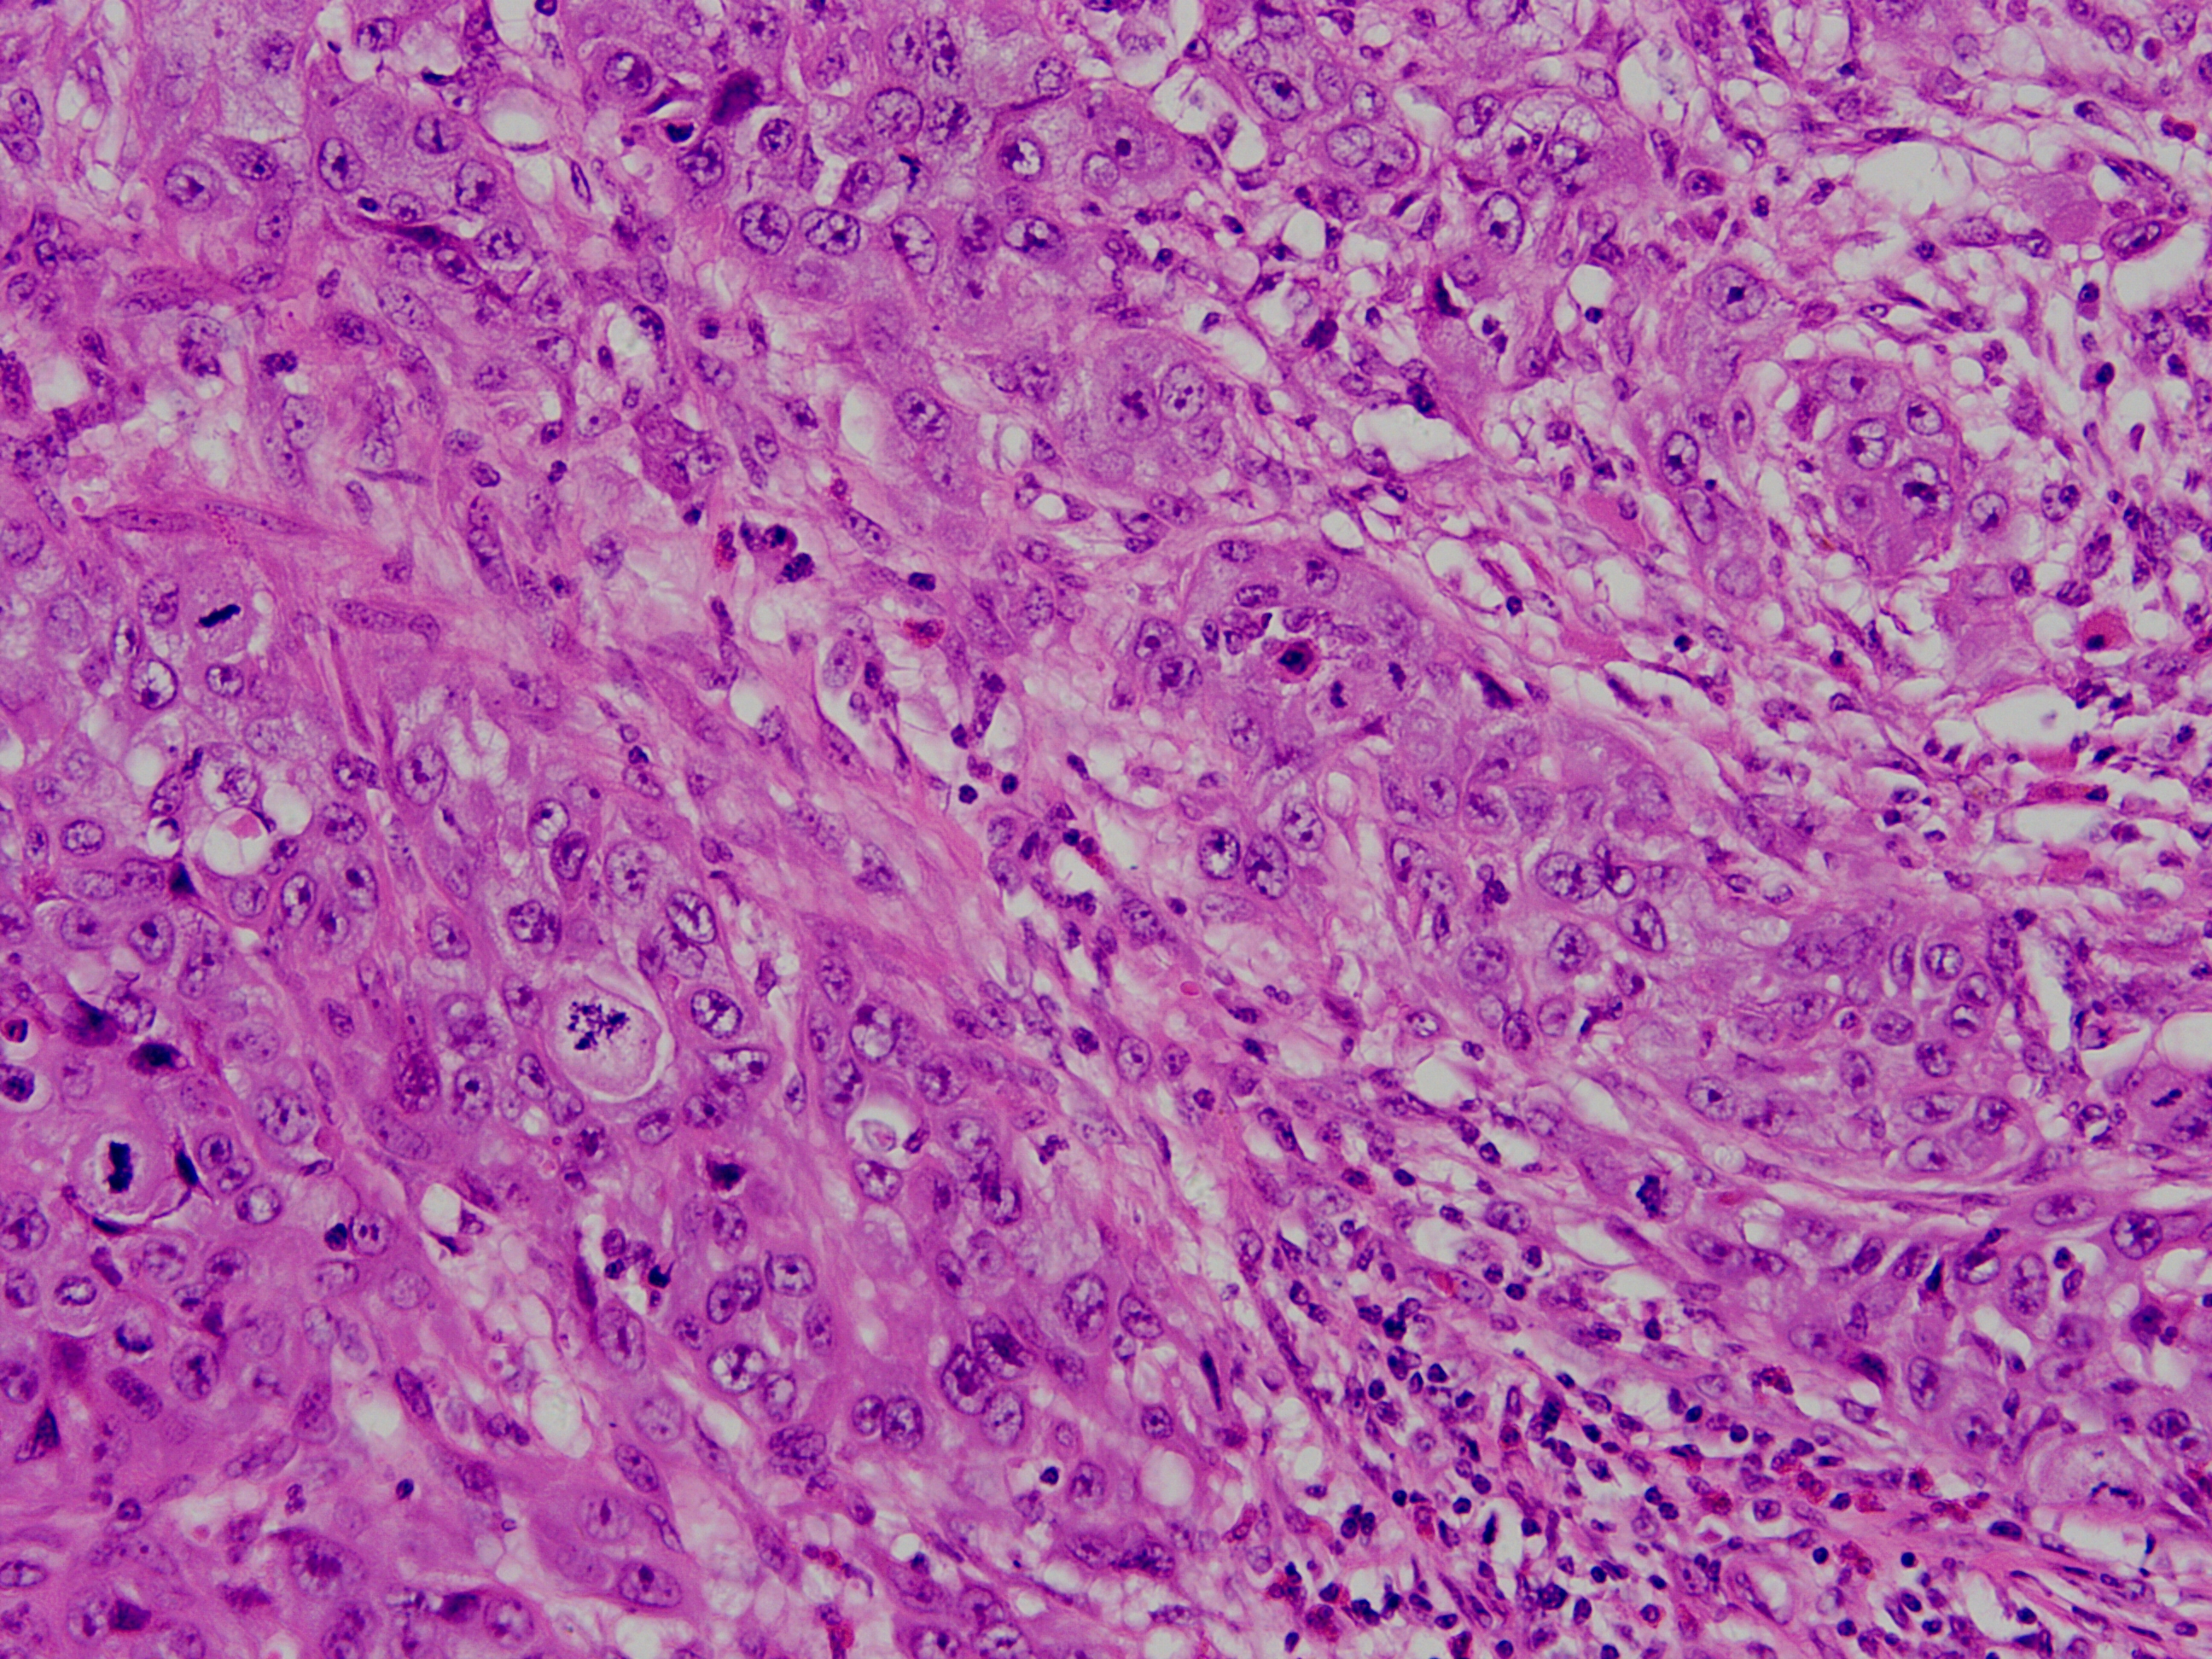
(H&E, total magnification 200×)
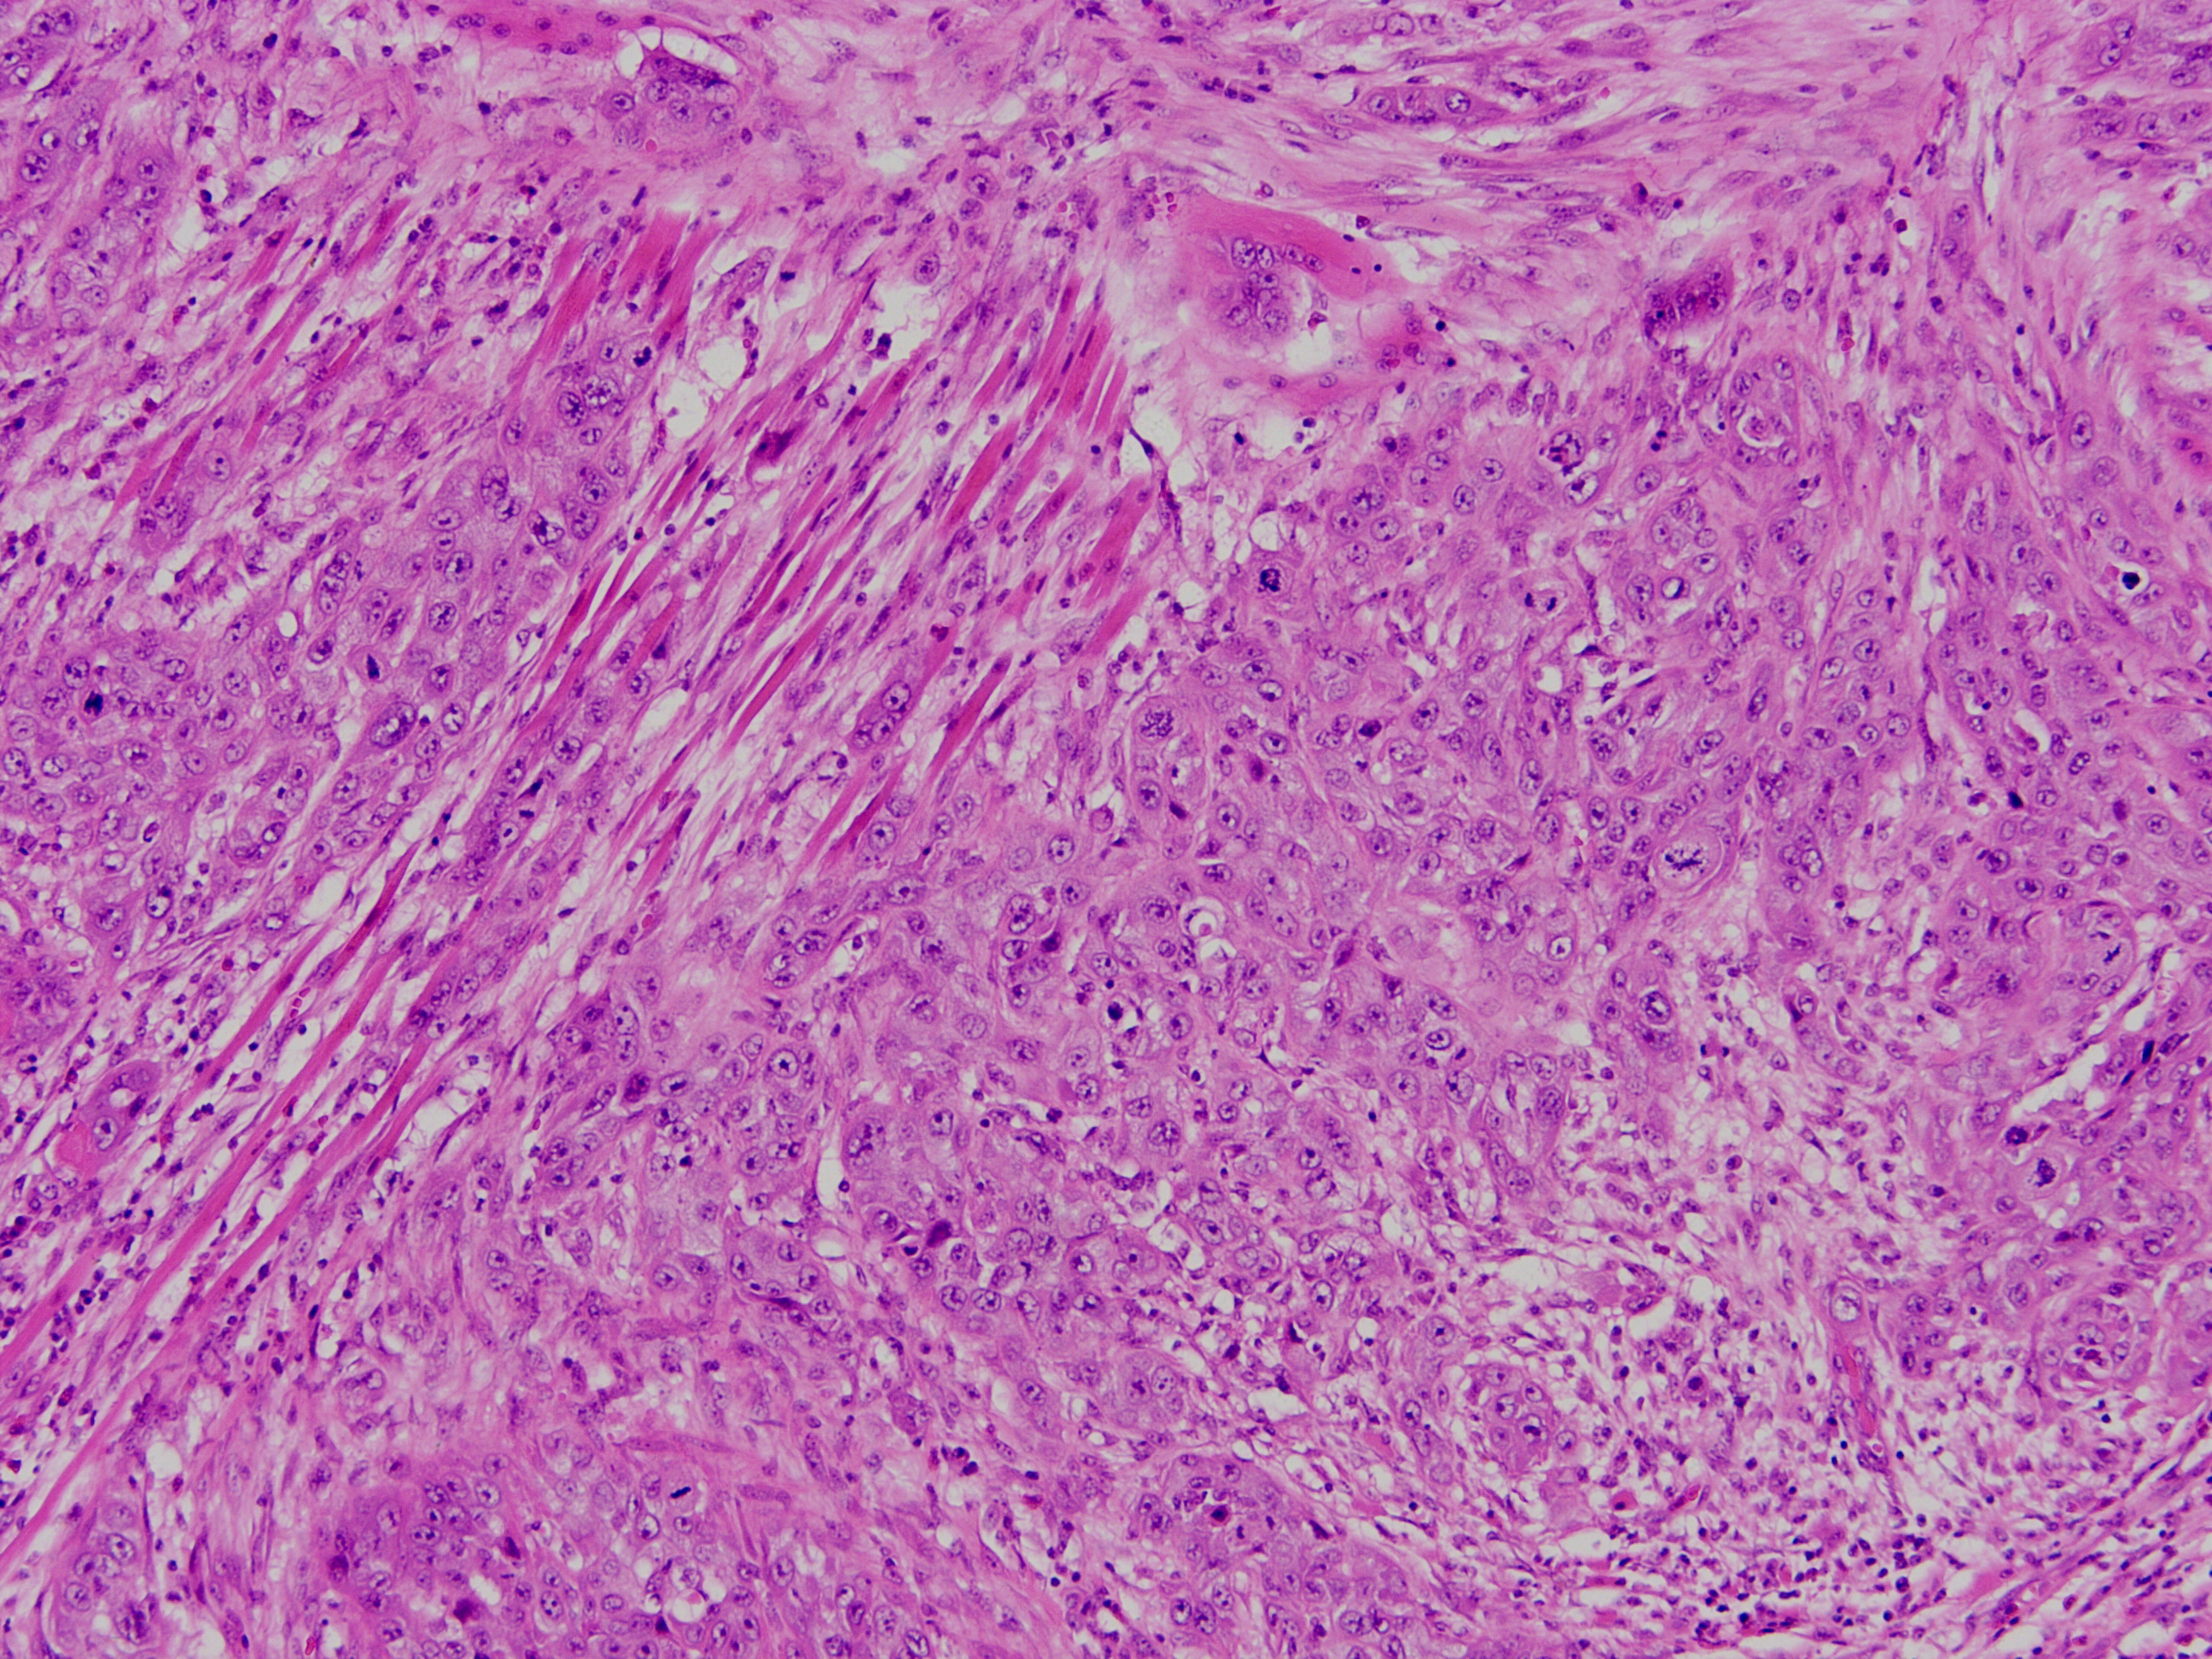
(H&E, total magnification 100×)
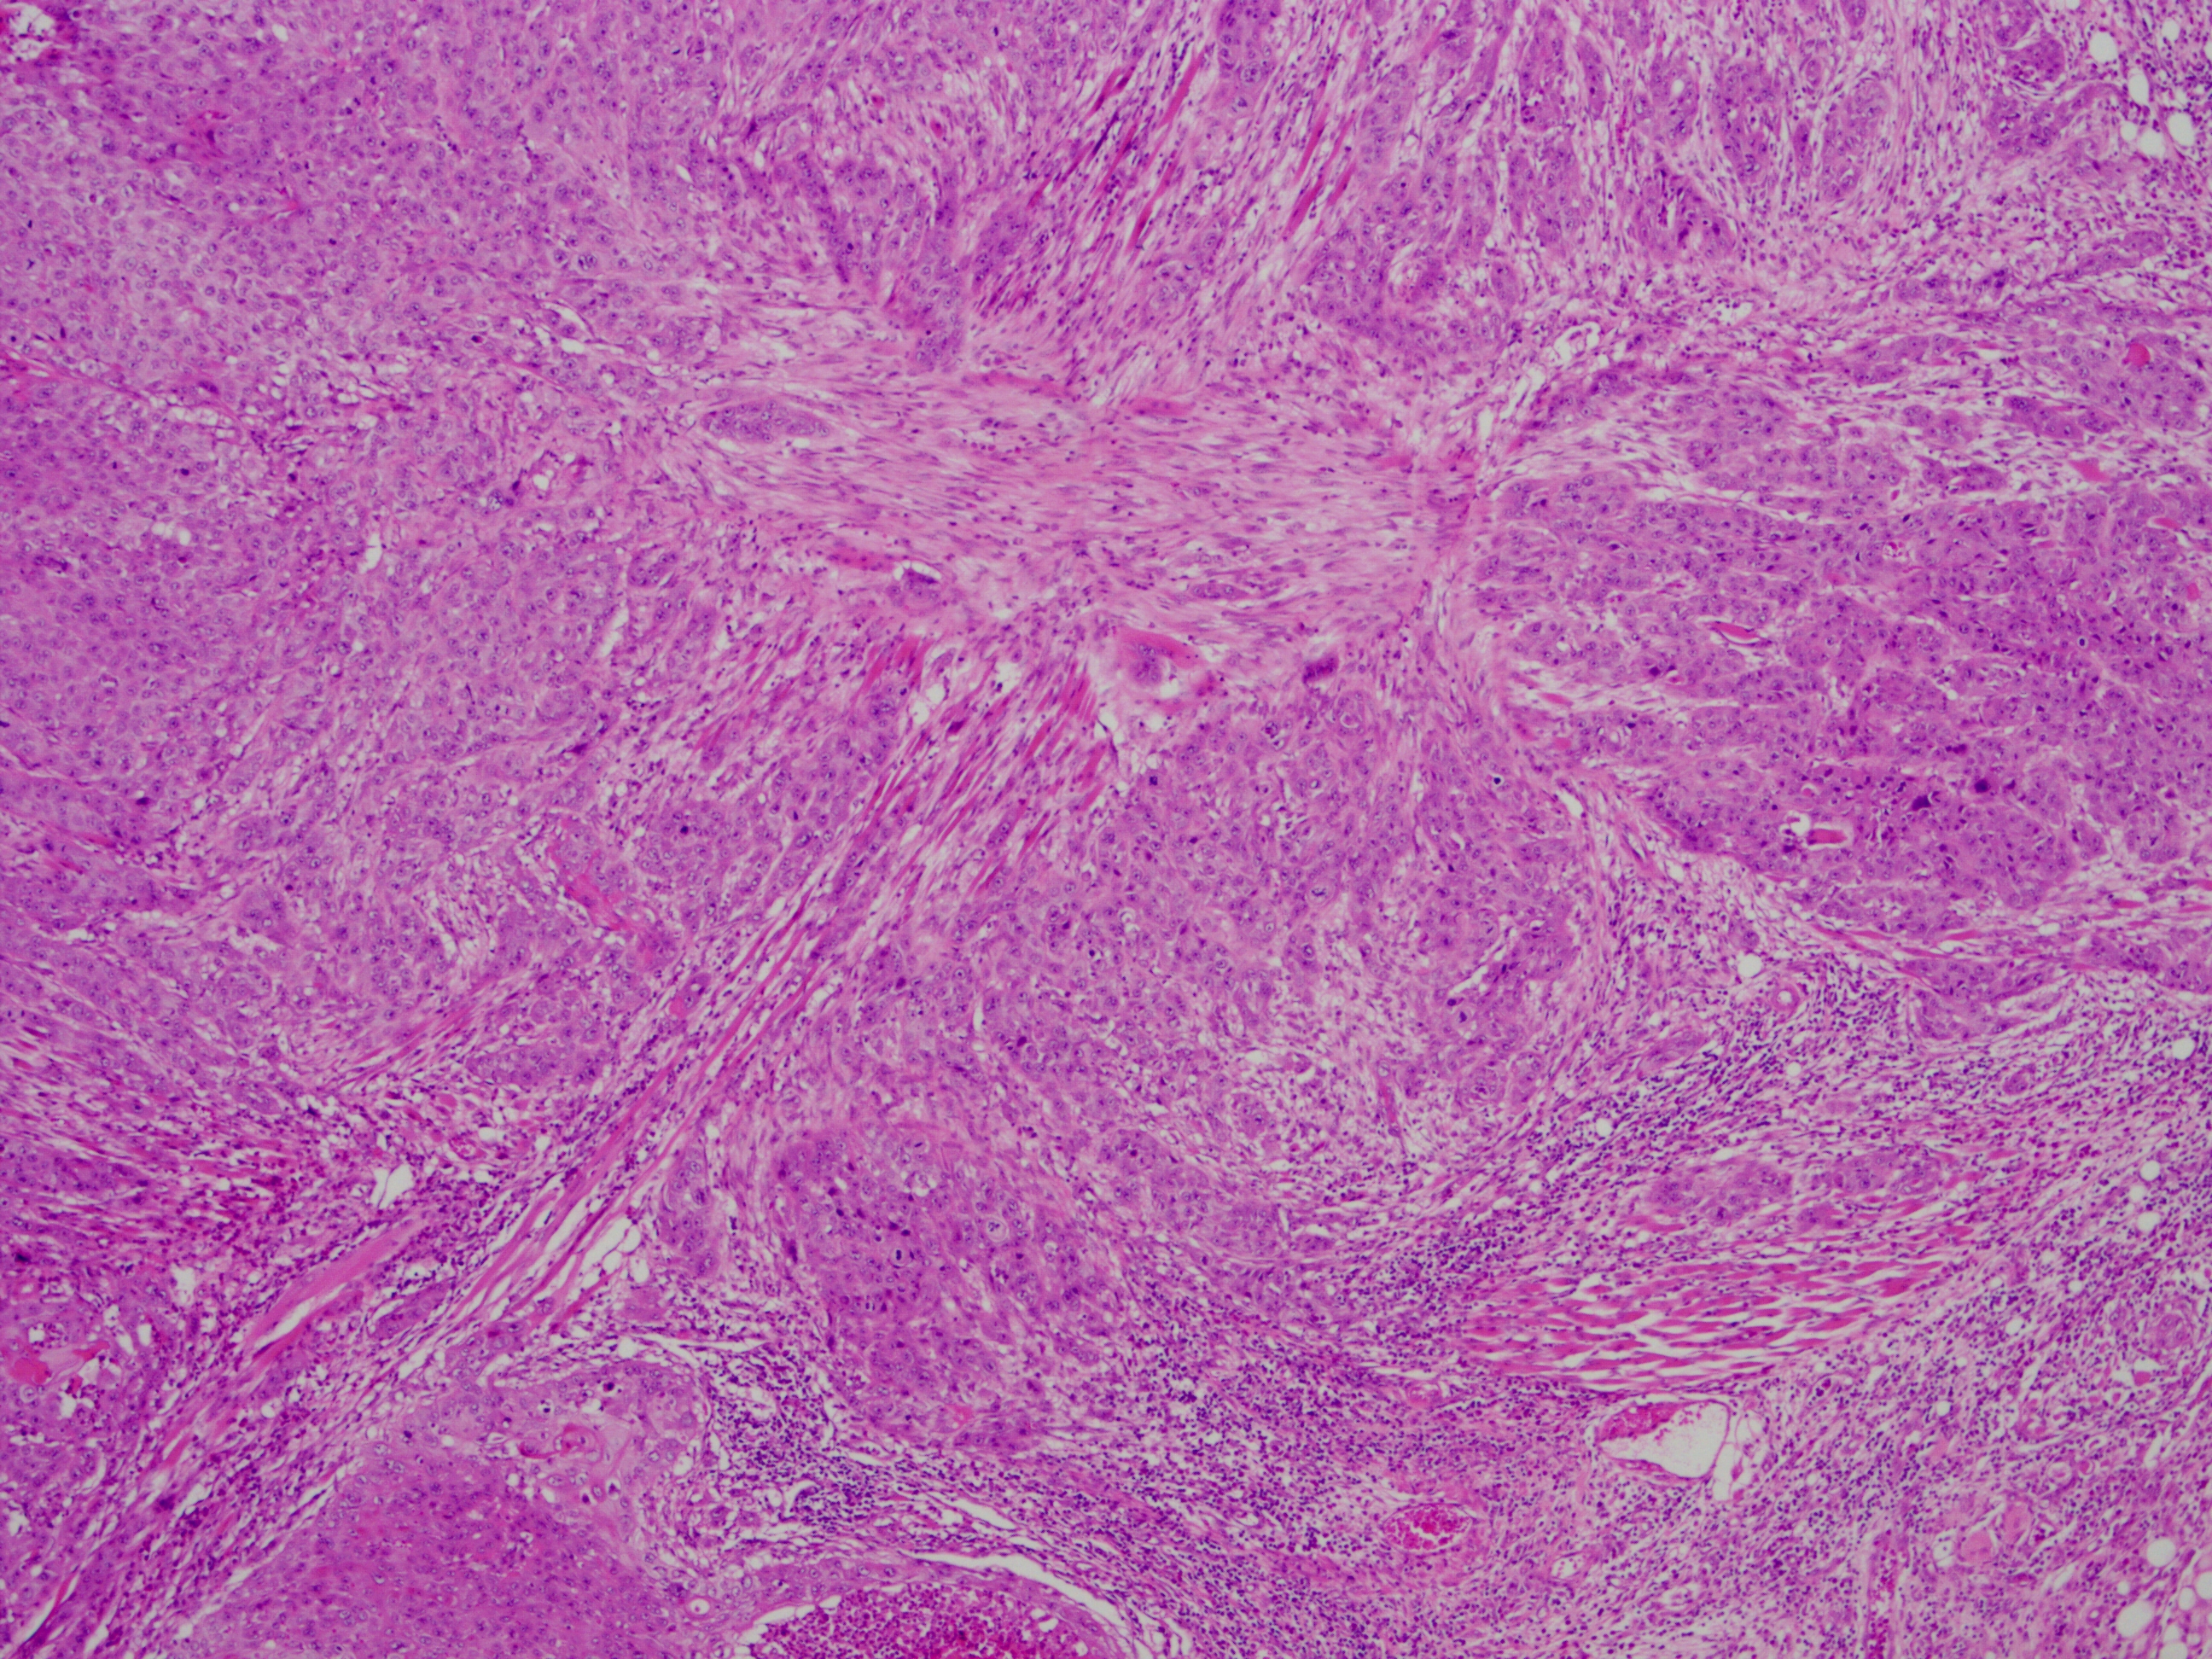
(H&E, total magnification 40×)
Light microscopy, hematoxylin and eosin stain, tissue from the tongue. In view is the tumor core.
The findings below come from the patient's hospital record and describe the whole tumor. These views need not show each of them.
{"diagnosis": "oral squamous cell carcinoma", "differentiation": "moderately differentiated", "recorded_in_chart": {"perineural_invasion": false, "vascular_invasion": false, "lymph_node_metastasis": false, "surgical_margin": "clear of tumor"}}